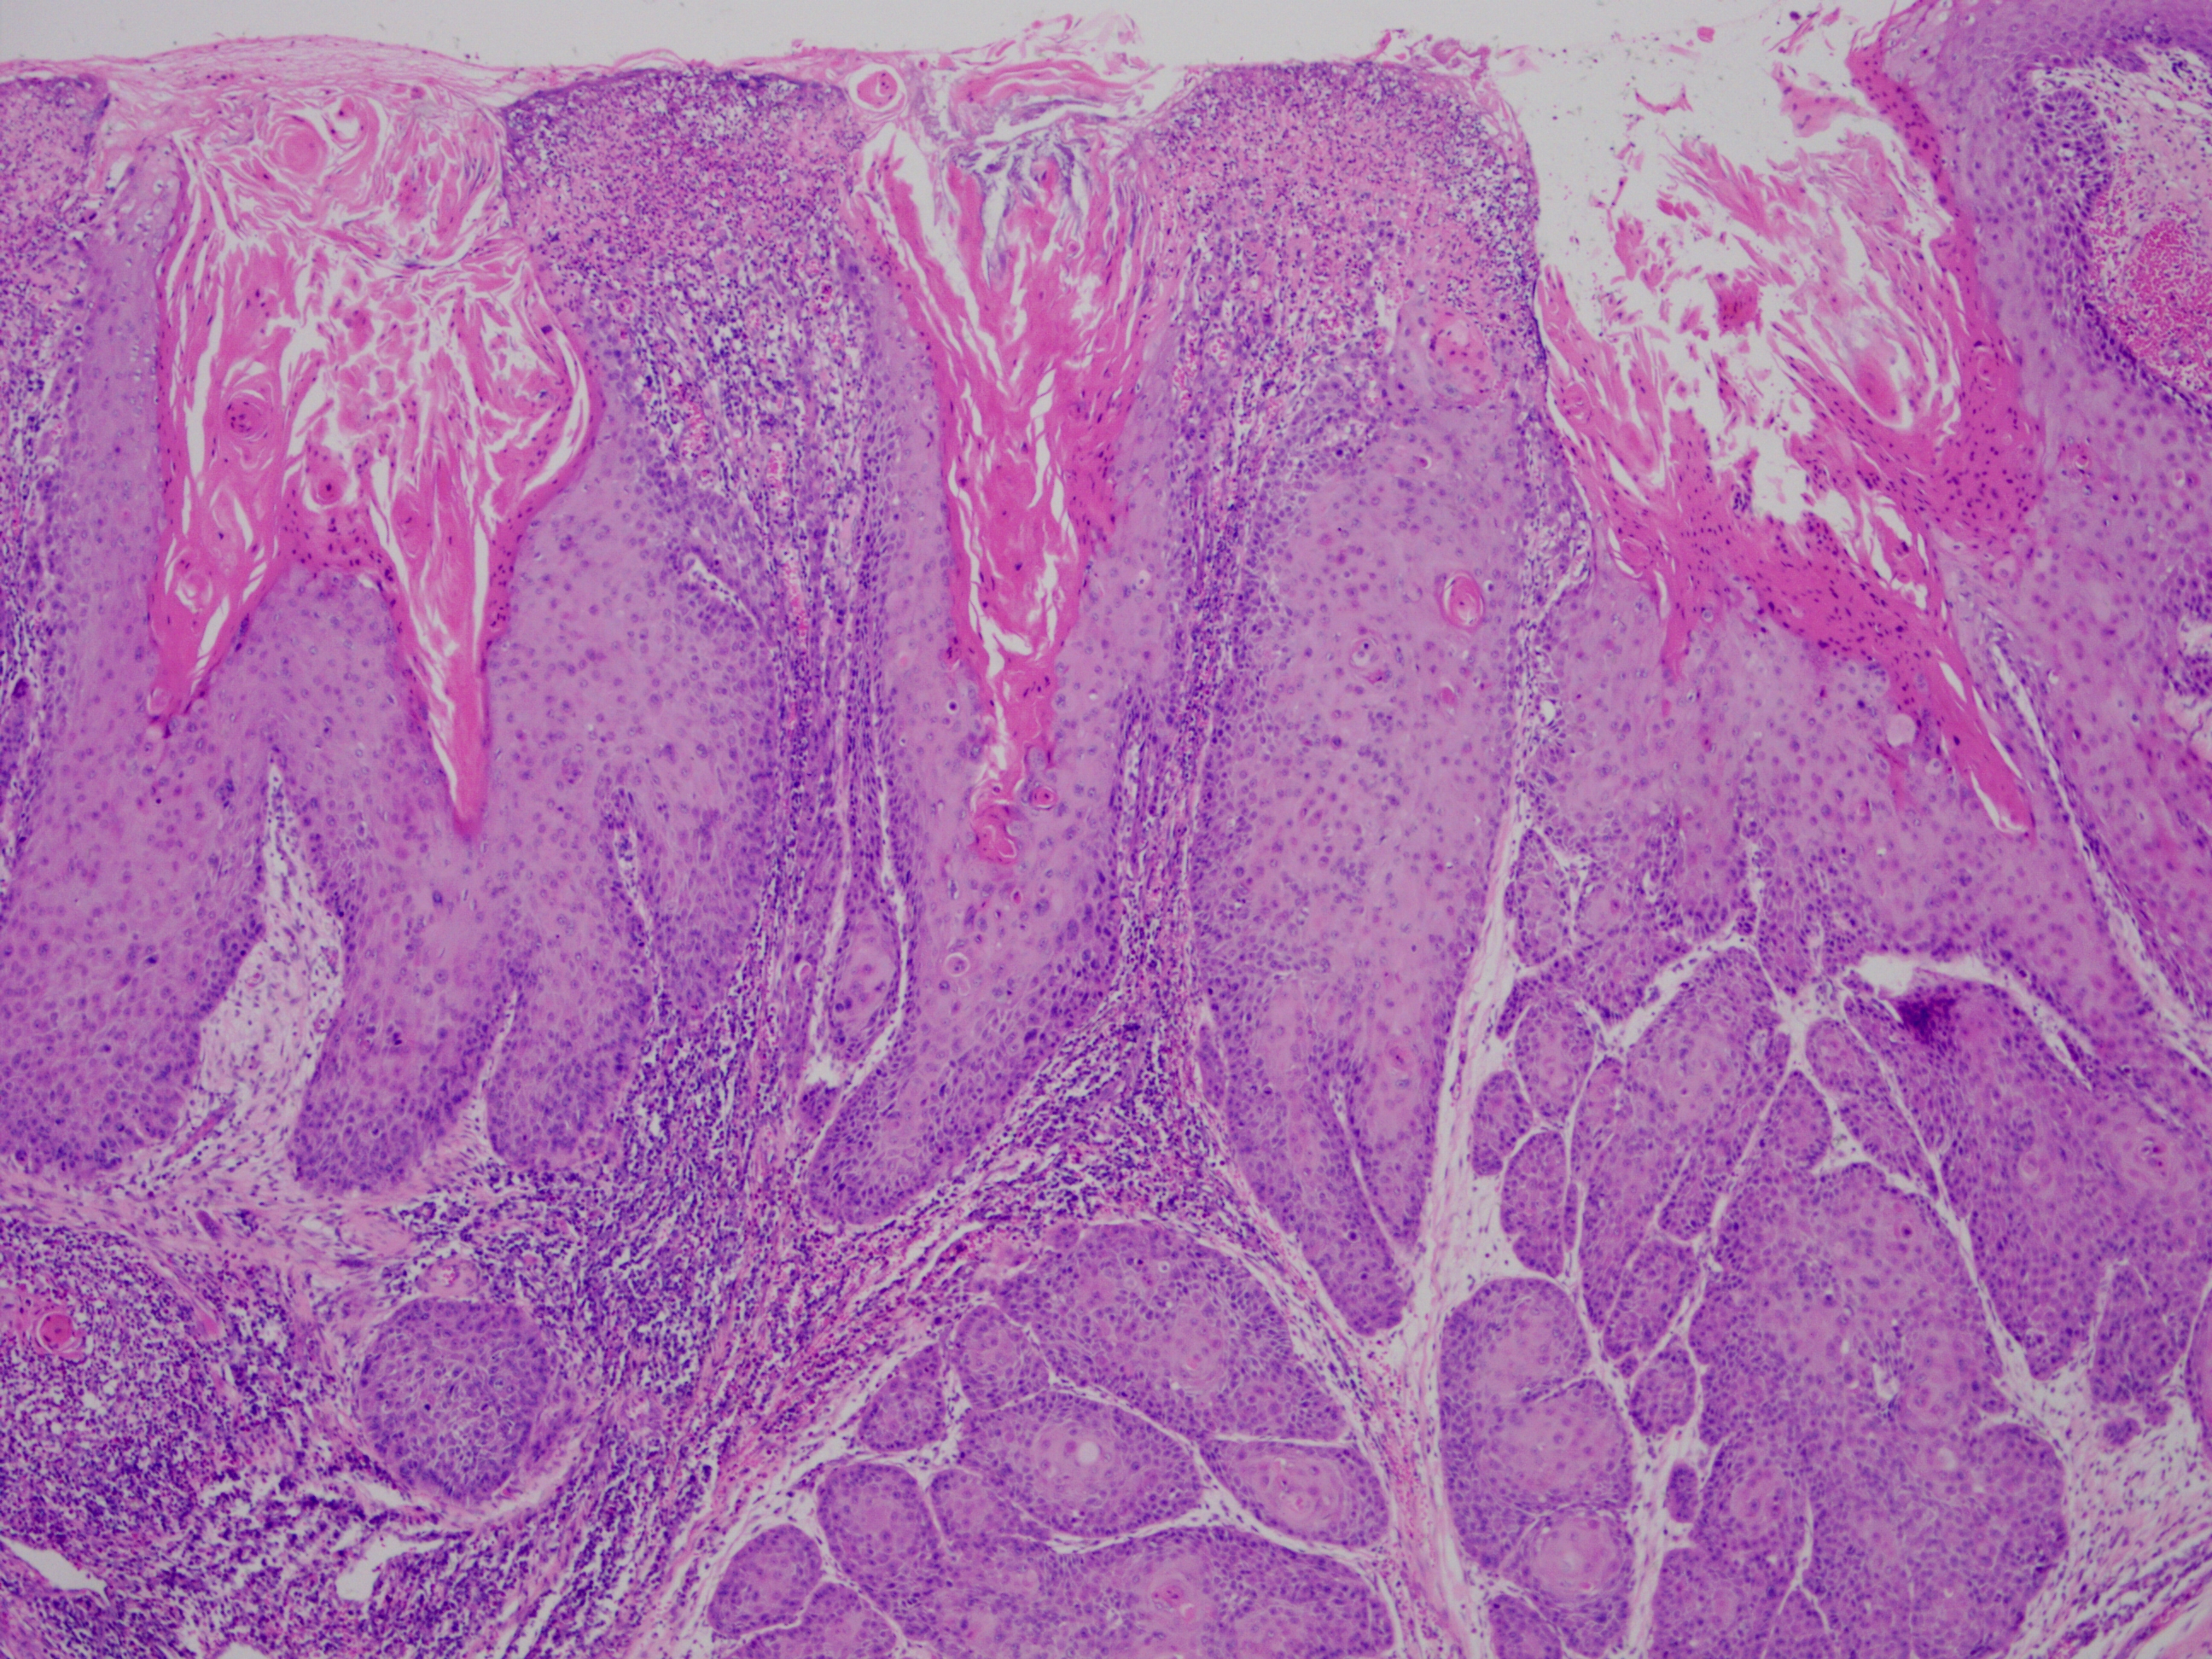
Image 1: H&E stain, ×40.
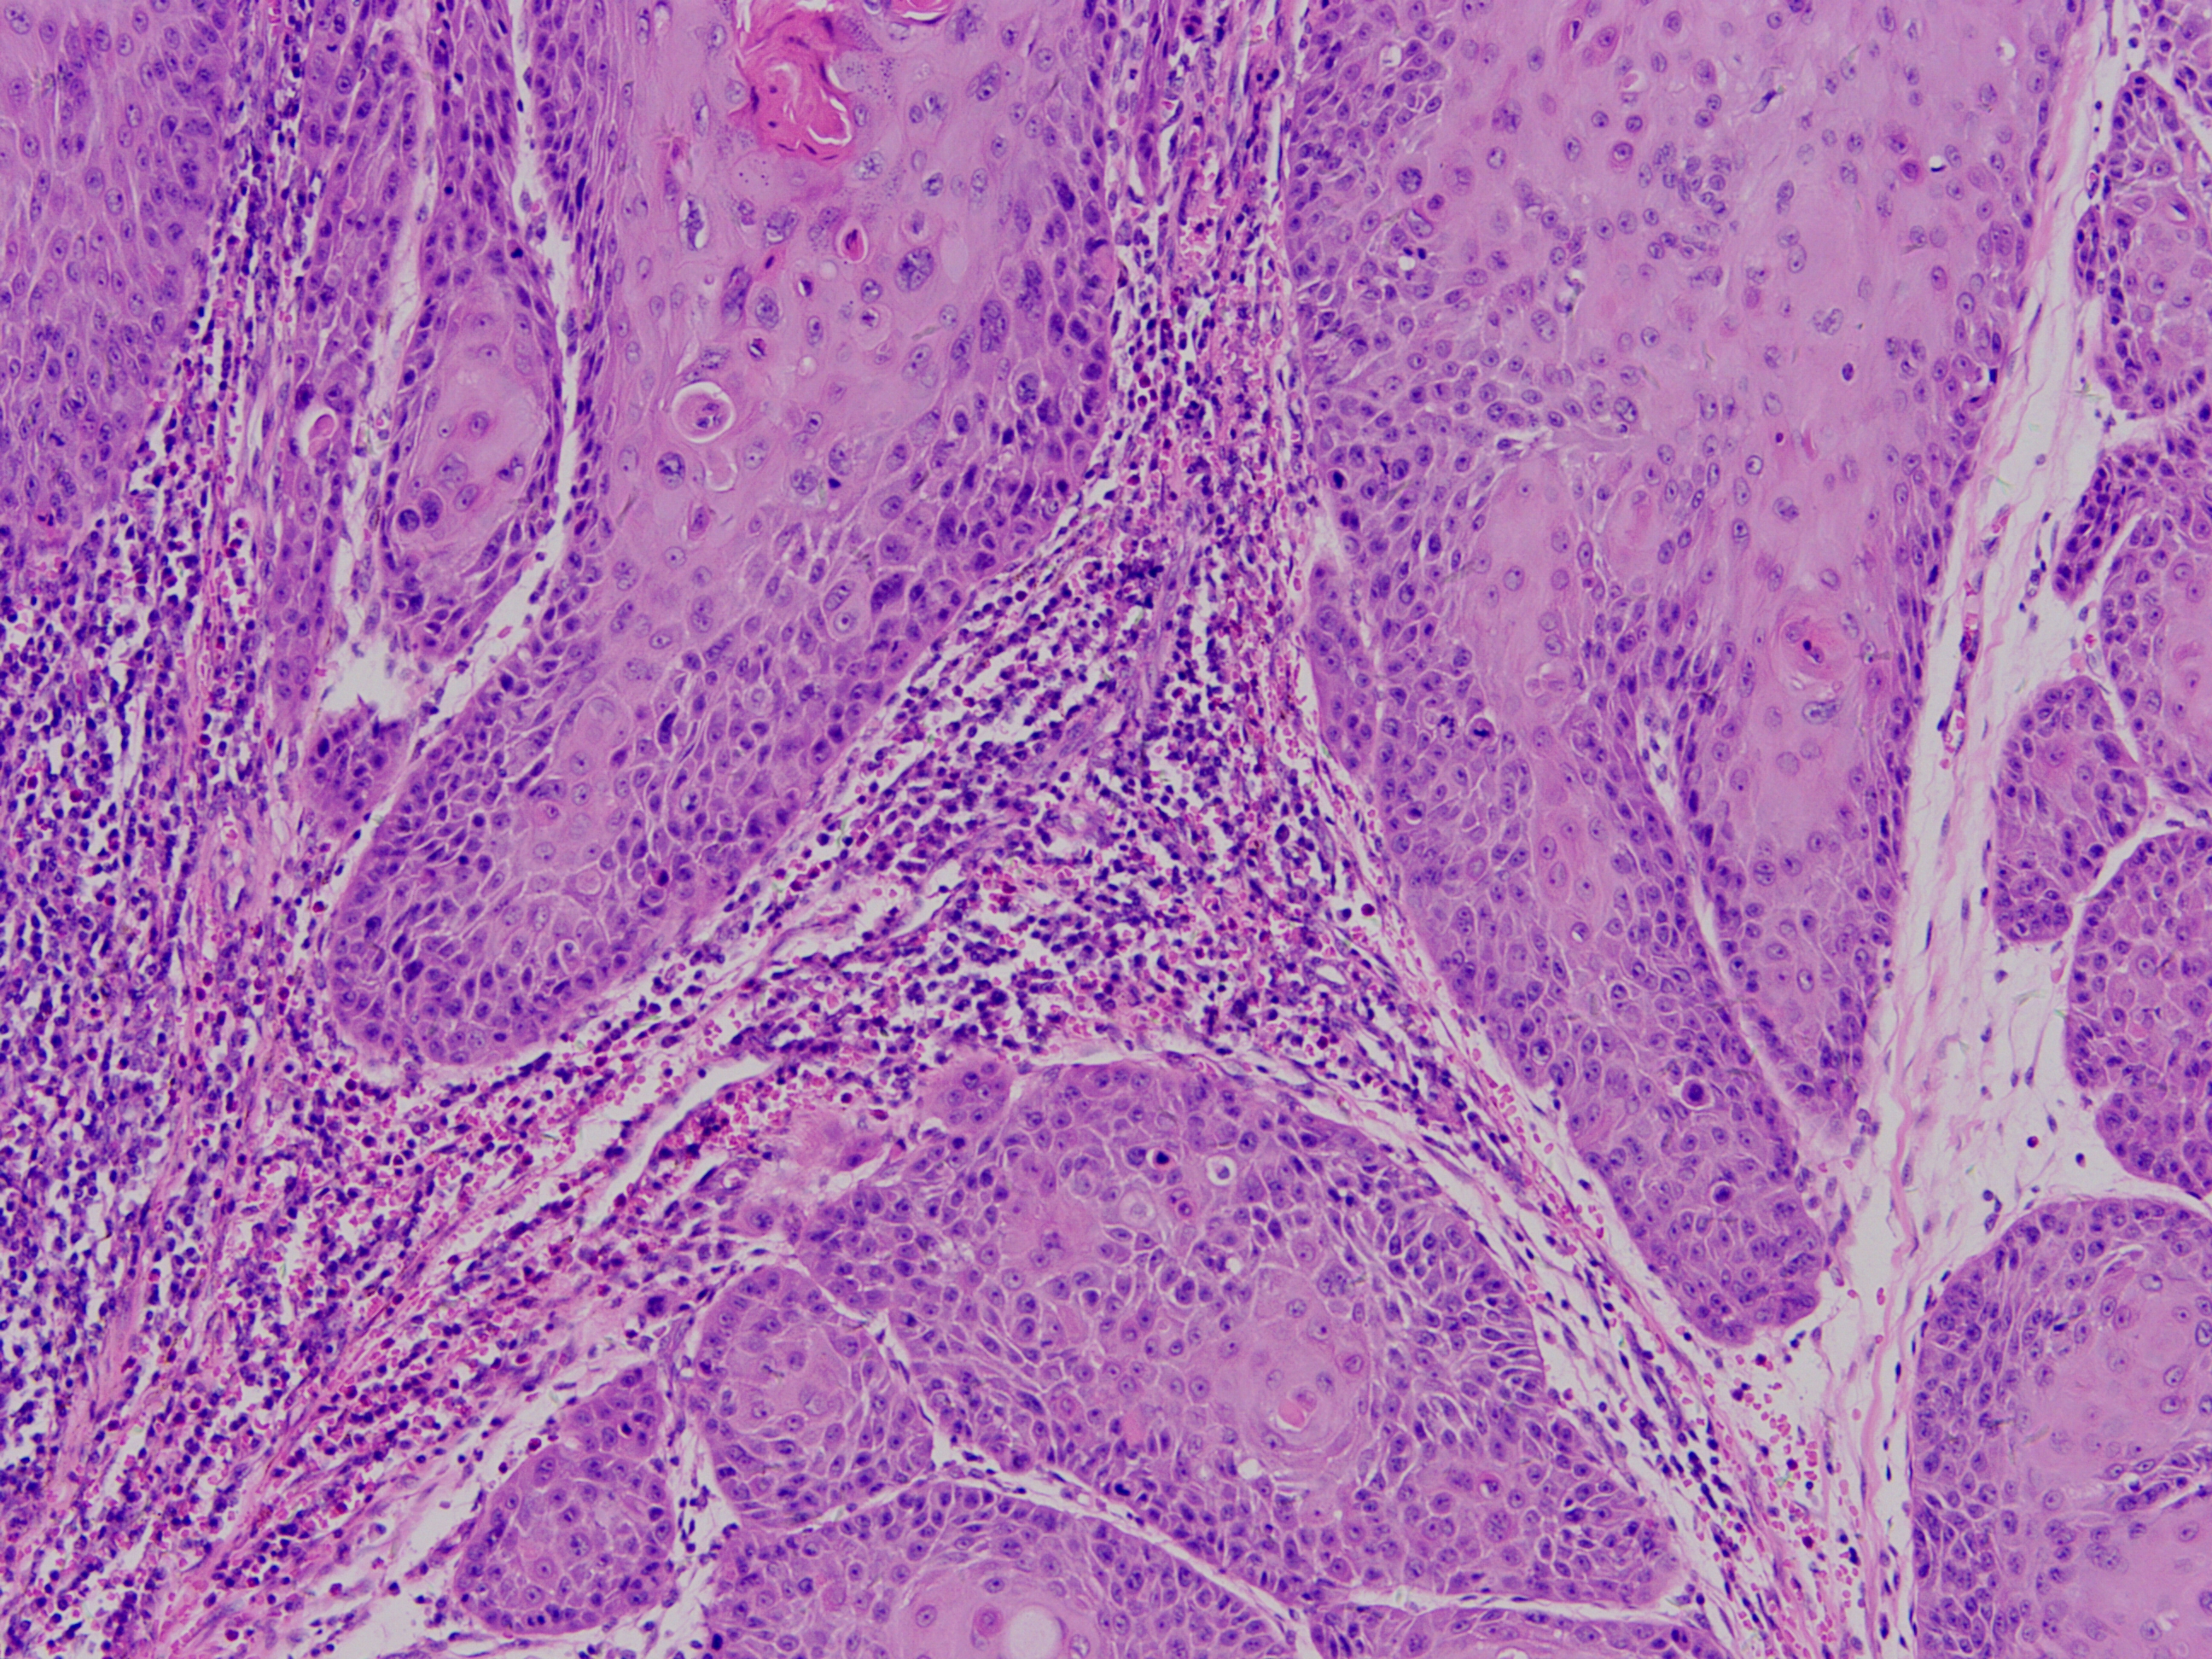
Image 2: H&E stain, ×100.
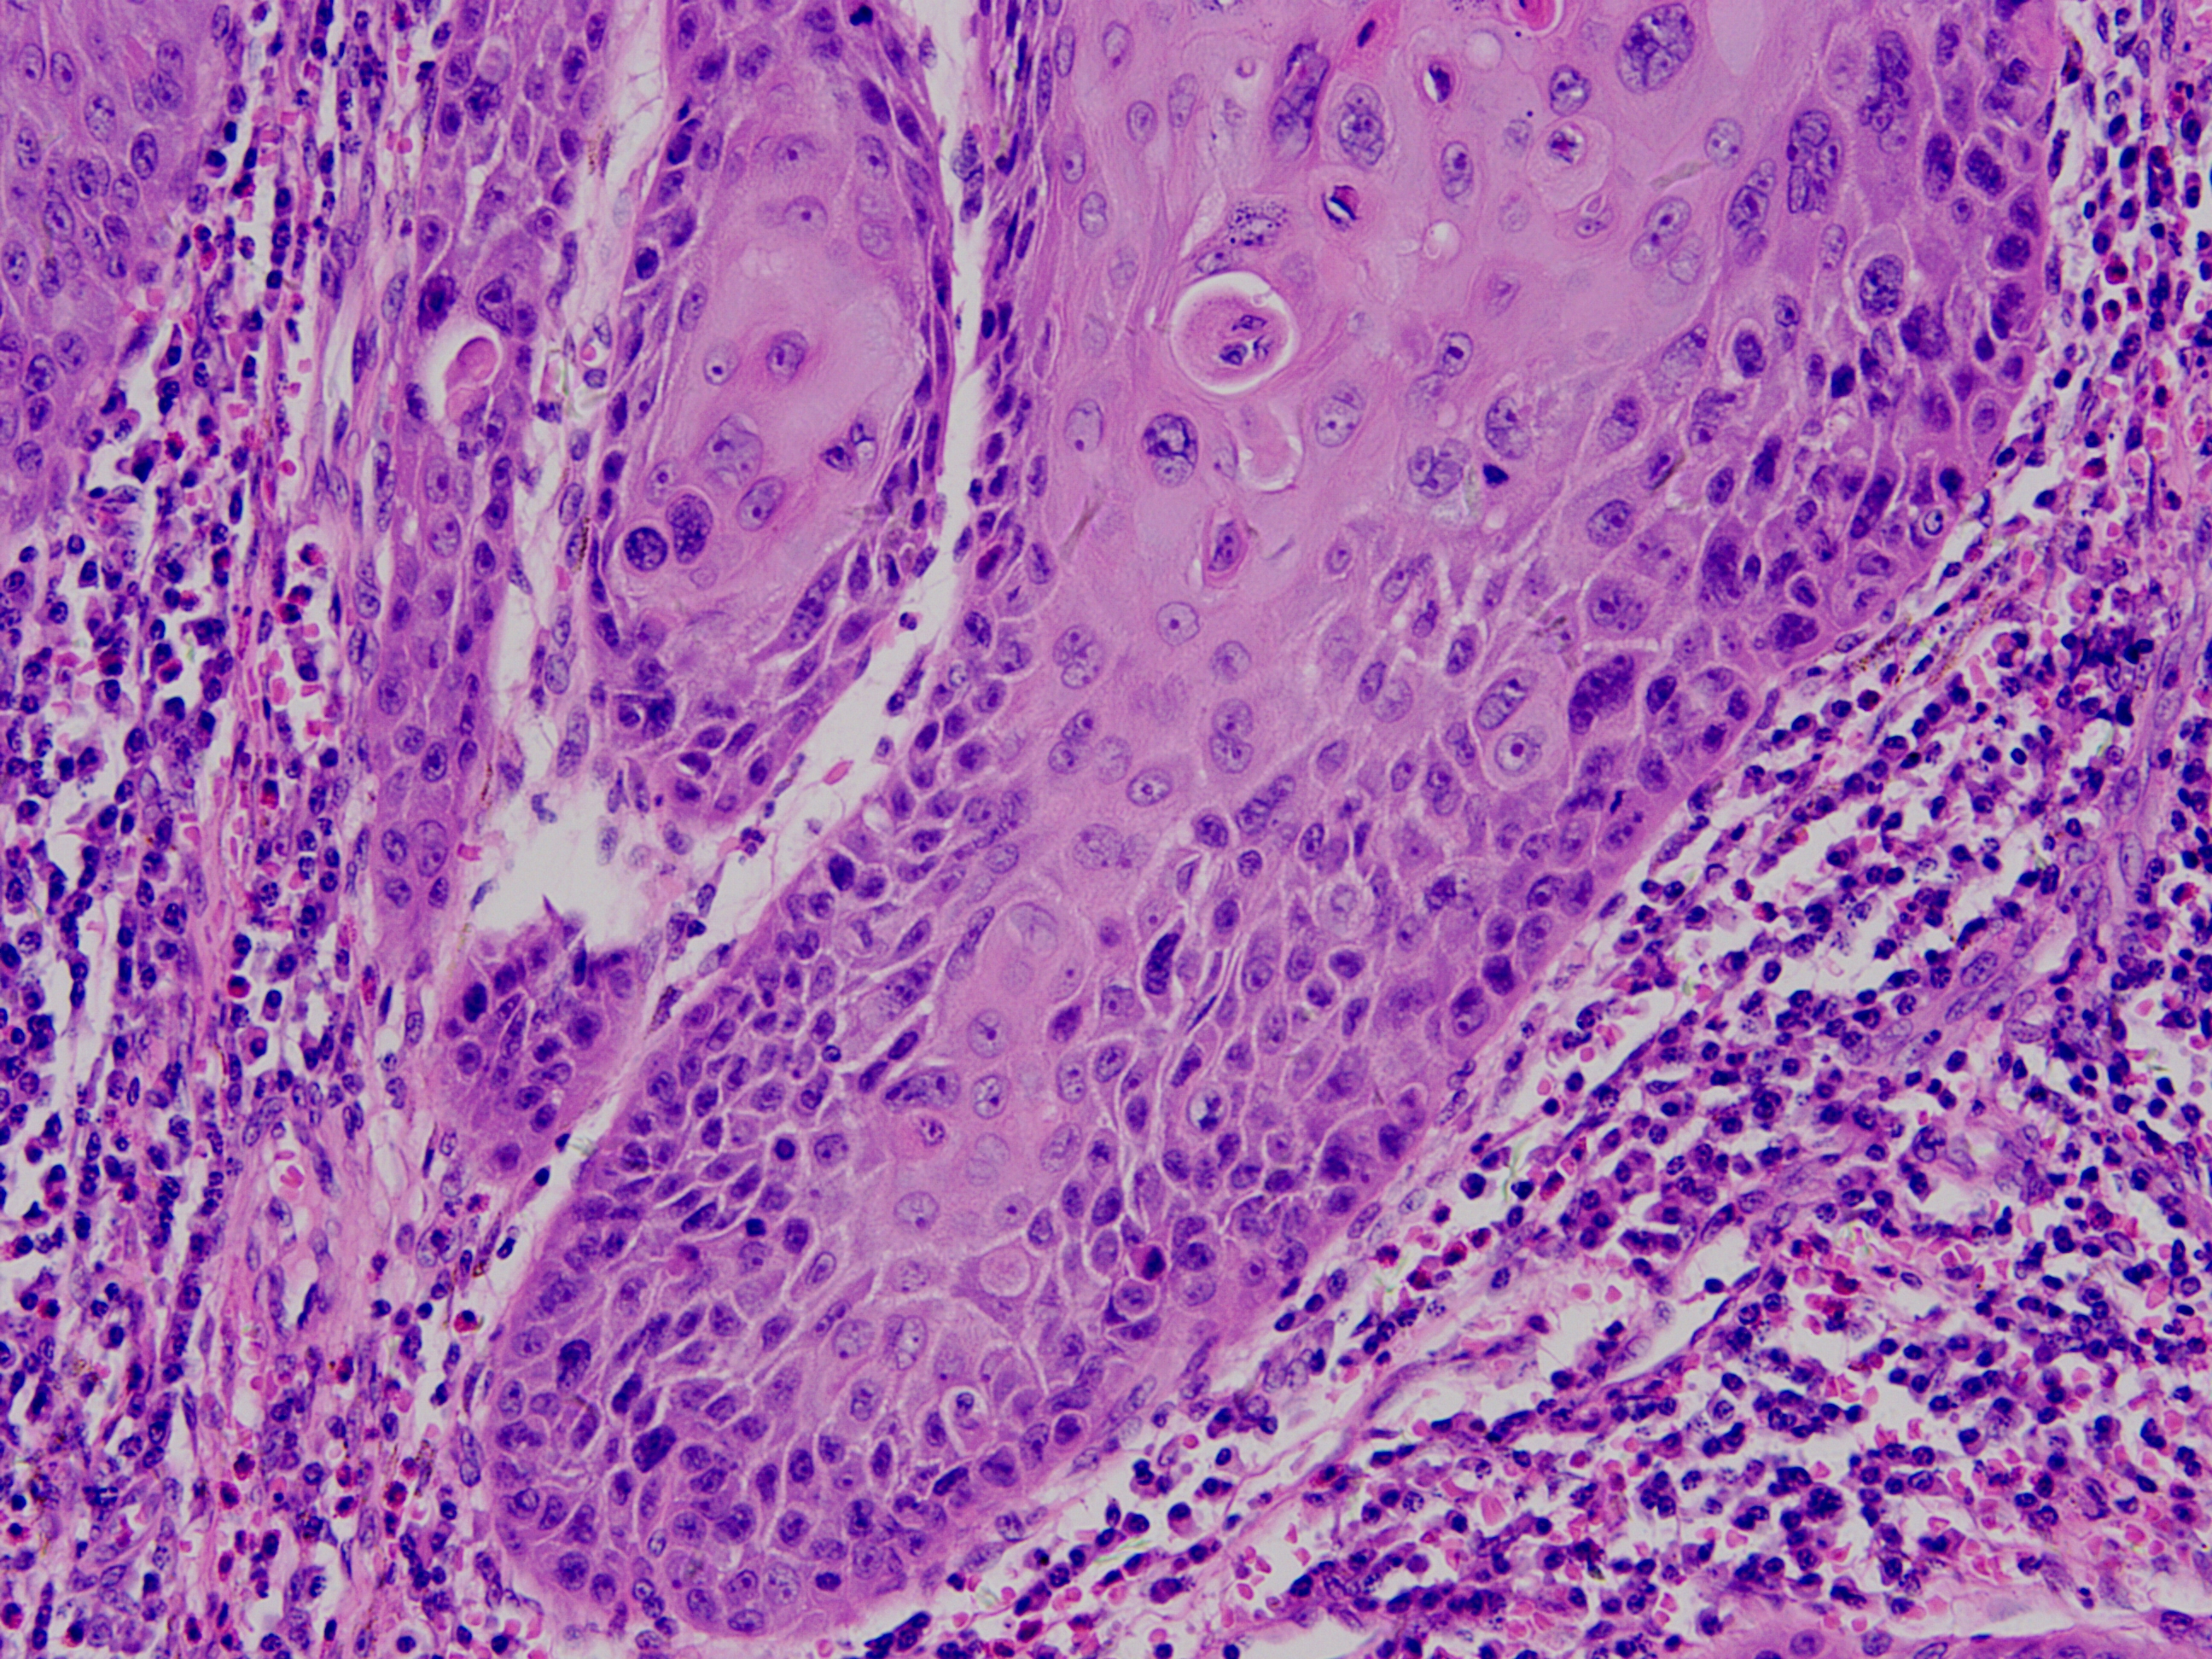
Image 3: H&E stain, ×200.
Hematoxylin and eosin section from the tongue, with the core of the tumor photographed through the microscope.
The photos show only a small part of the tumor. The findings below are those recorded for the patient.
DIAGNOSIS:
Well differentiated oral squamous cell carcinoma.
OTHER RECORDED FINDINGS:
Recorded findings include perineural invasion (PNI). There is no record of vascular invasion or regional lymph node metastasis. The surgical margin was recorded as clear of tumor.